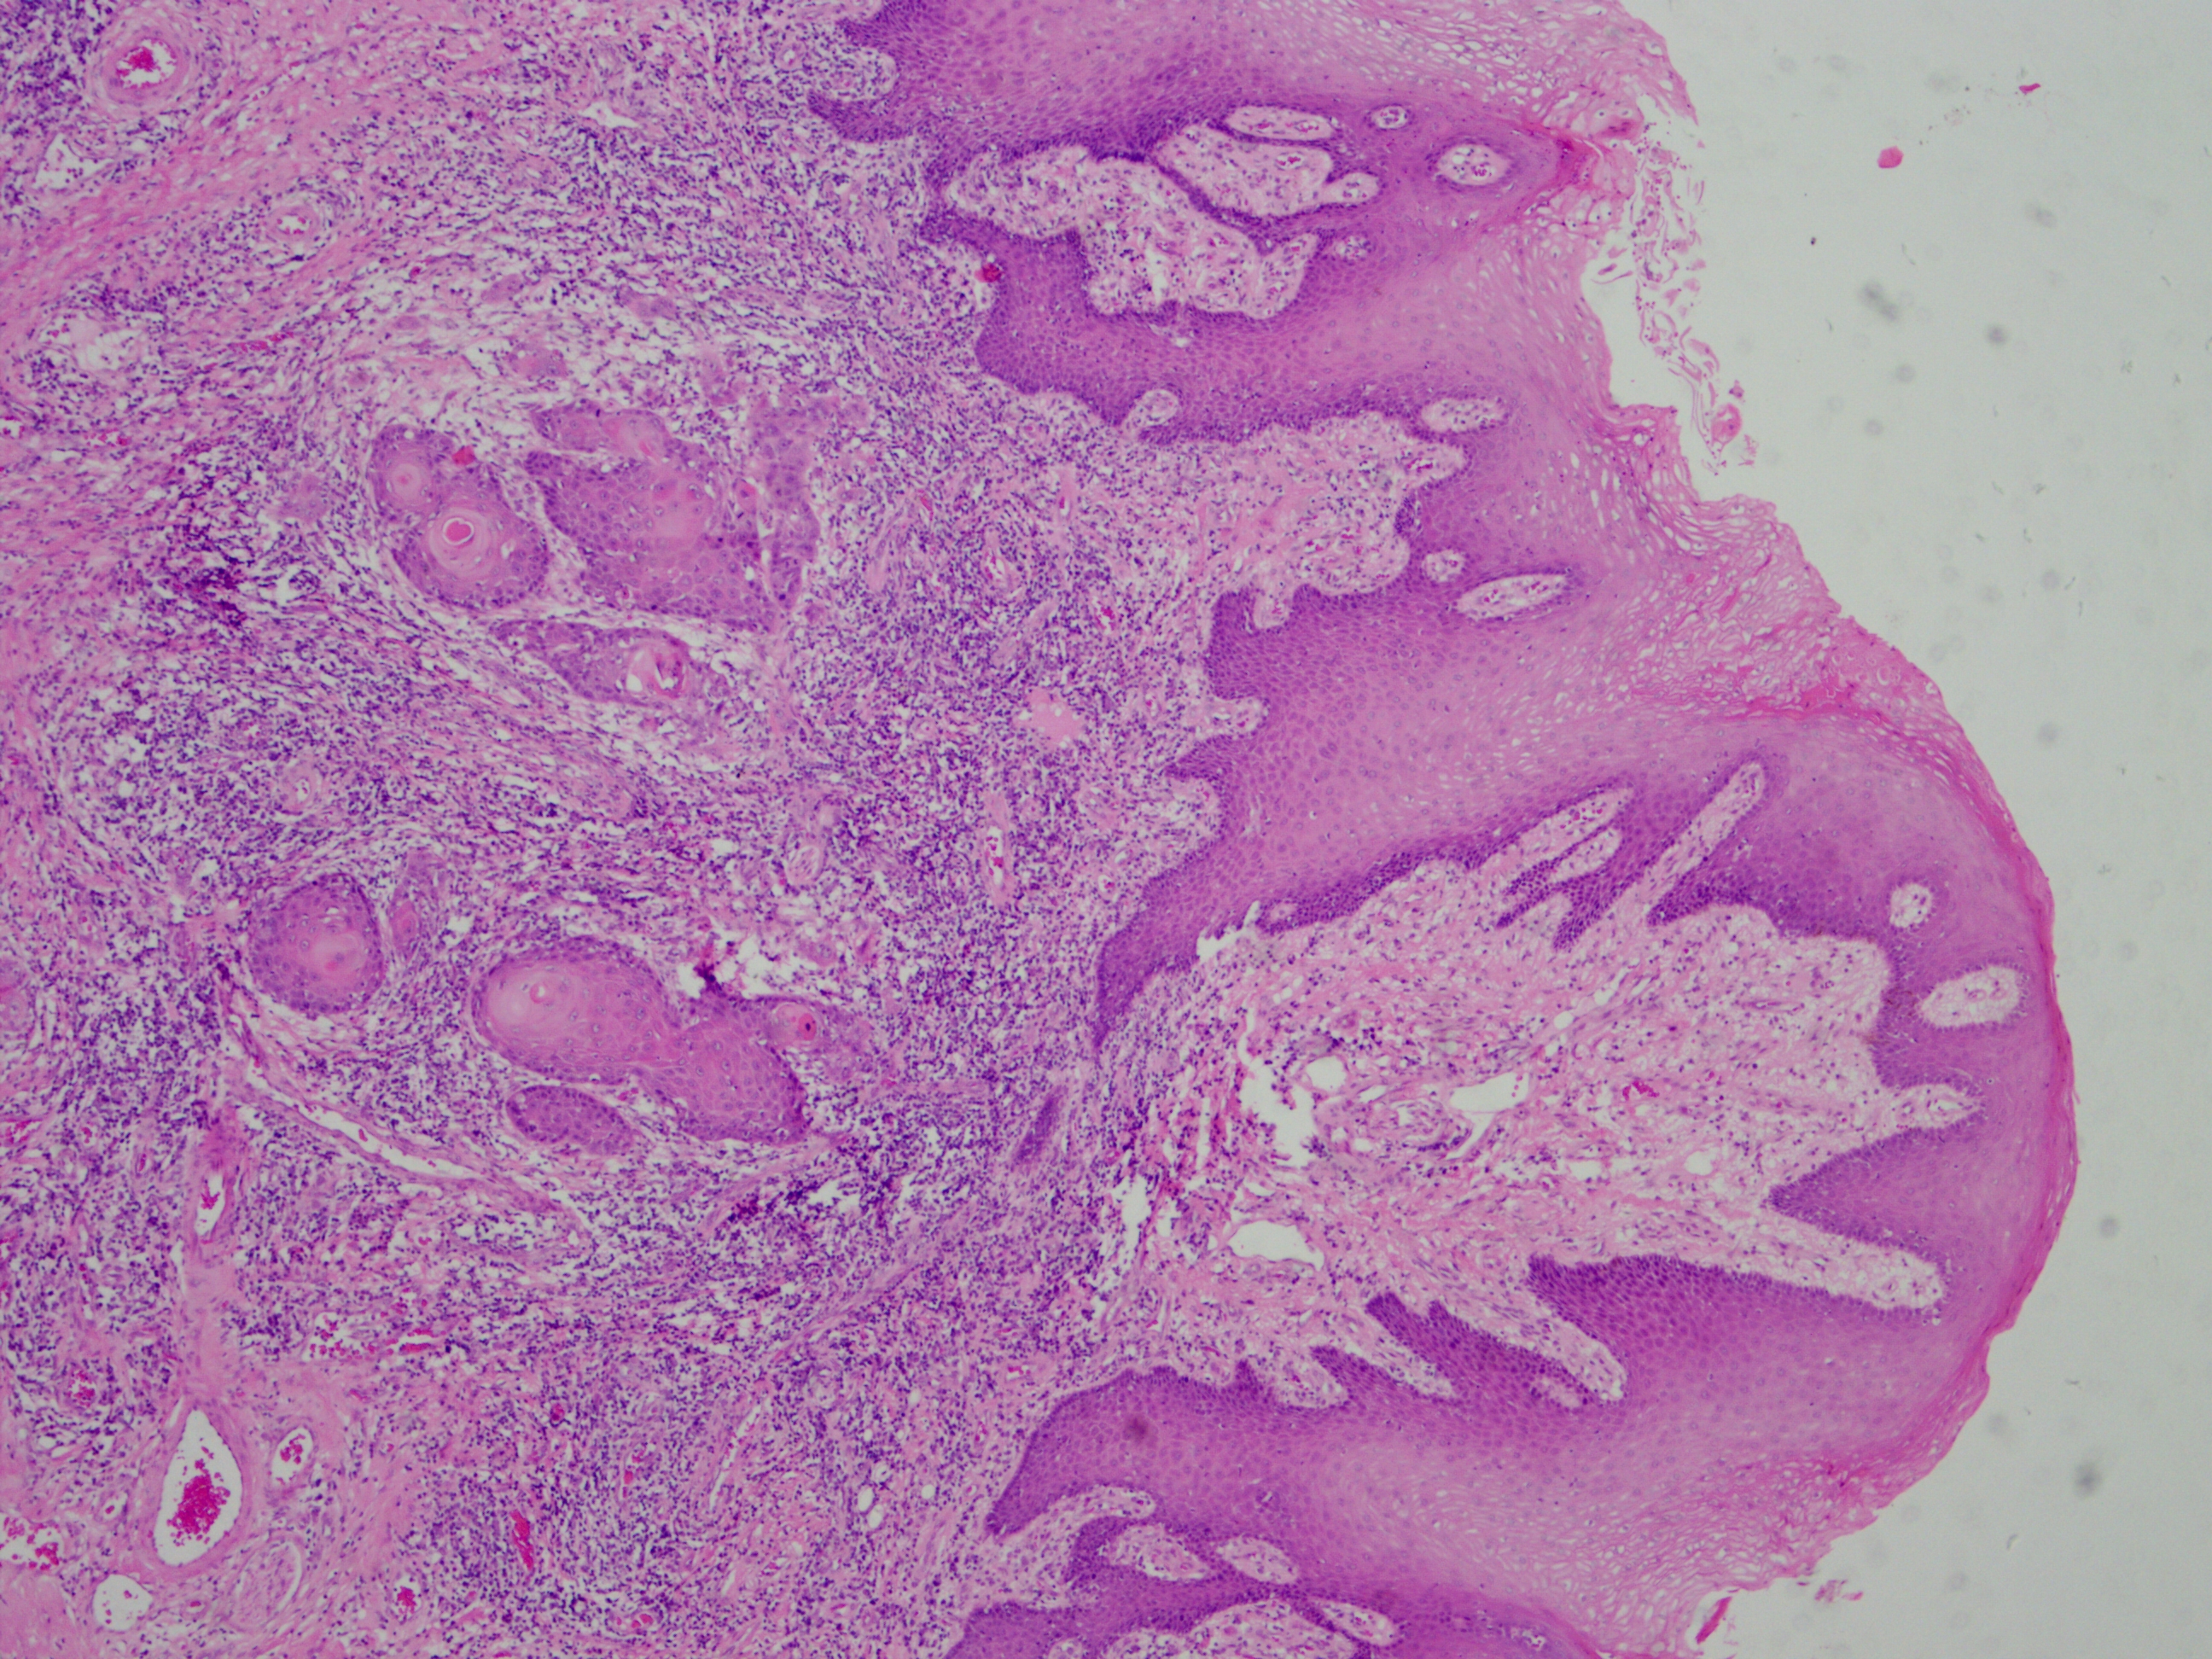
Figure 1. H&E, original magnification x40.
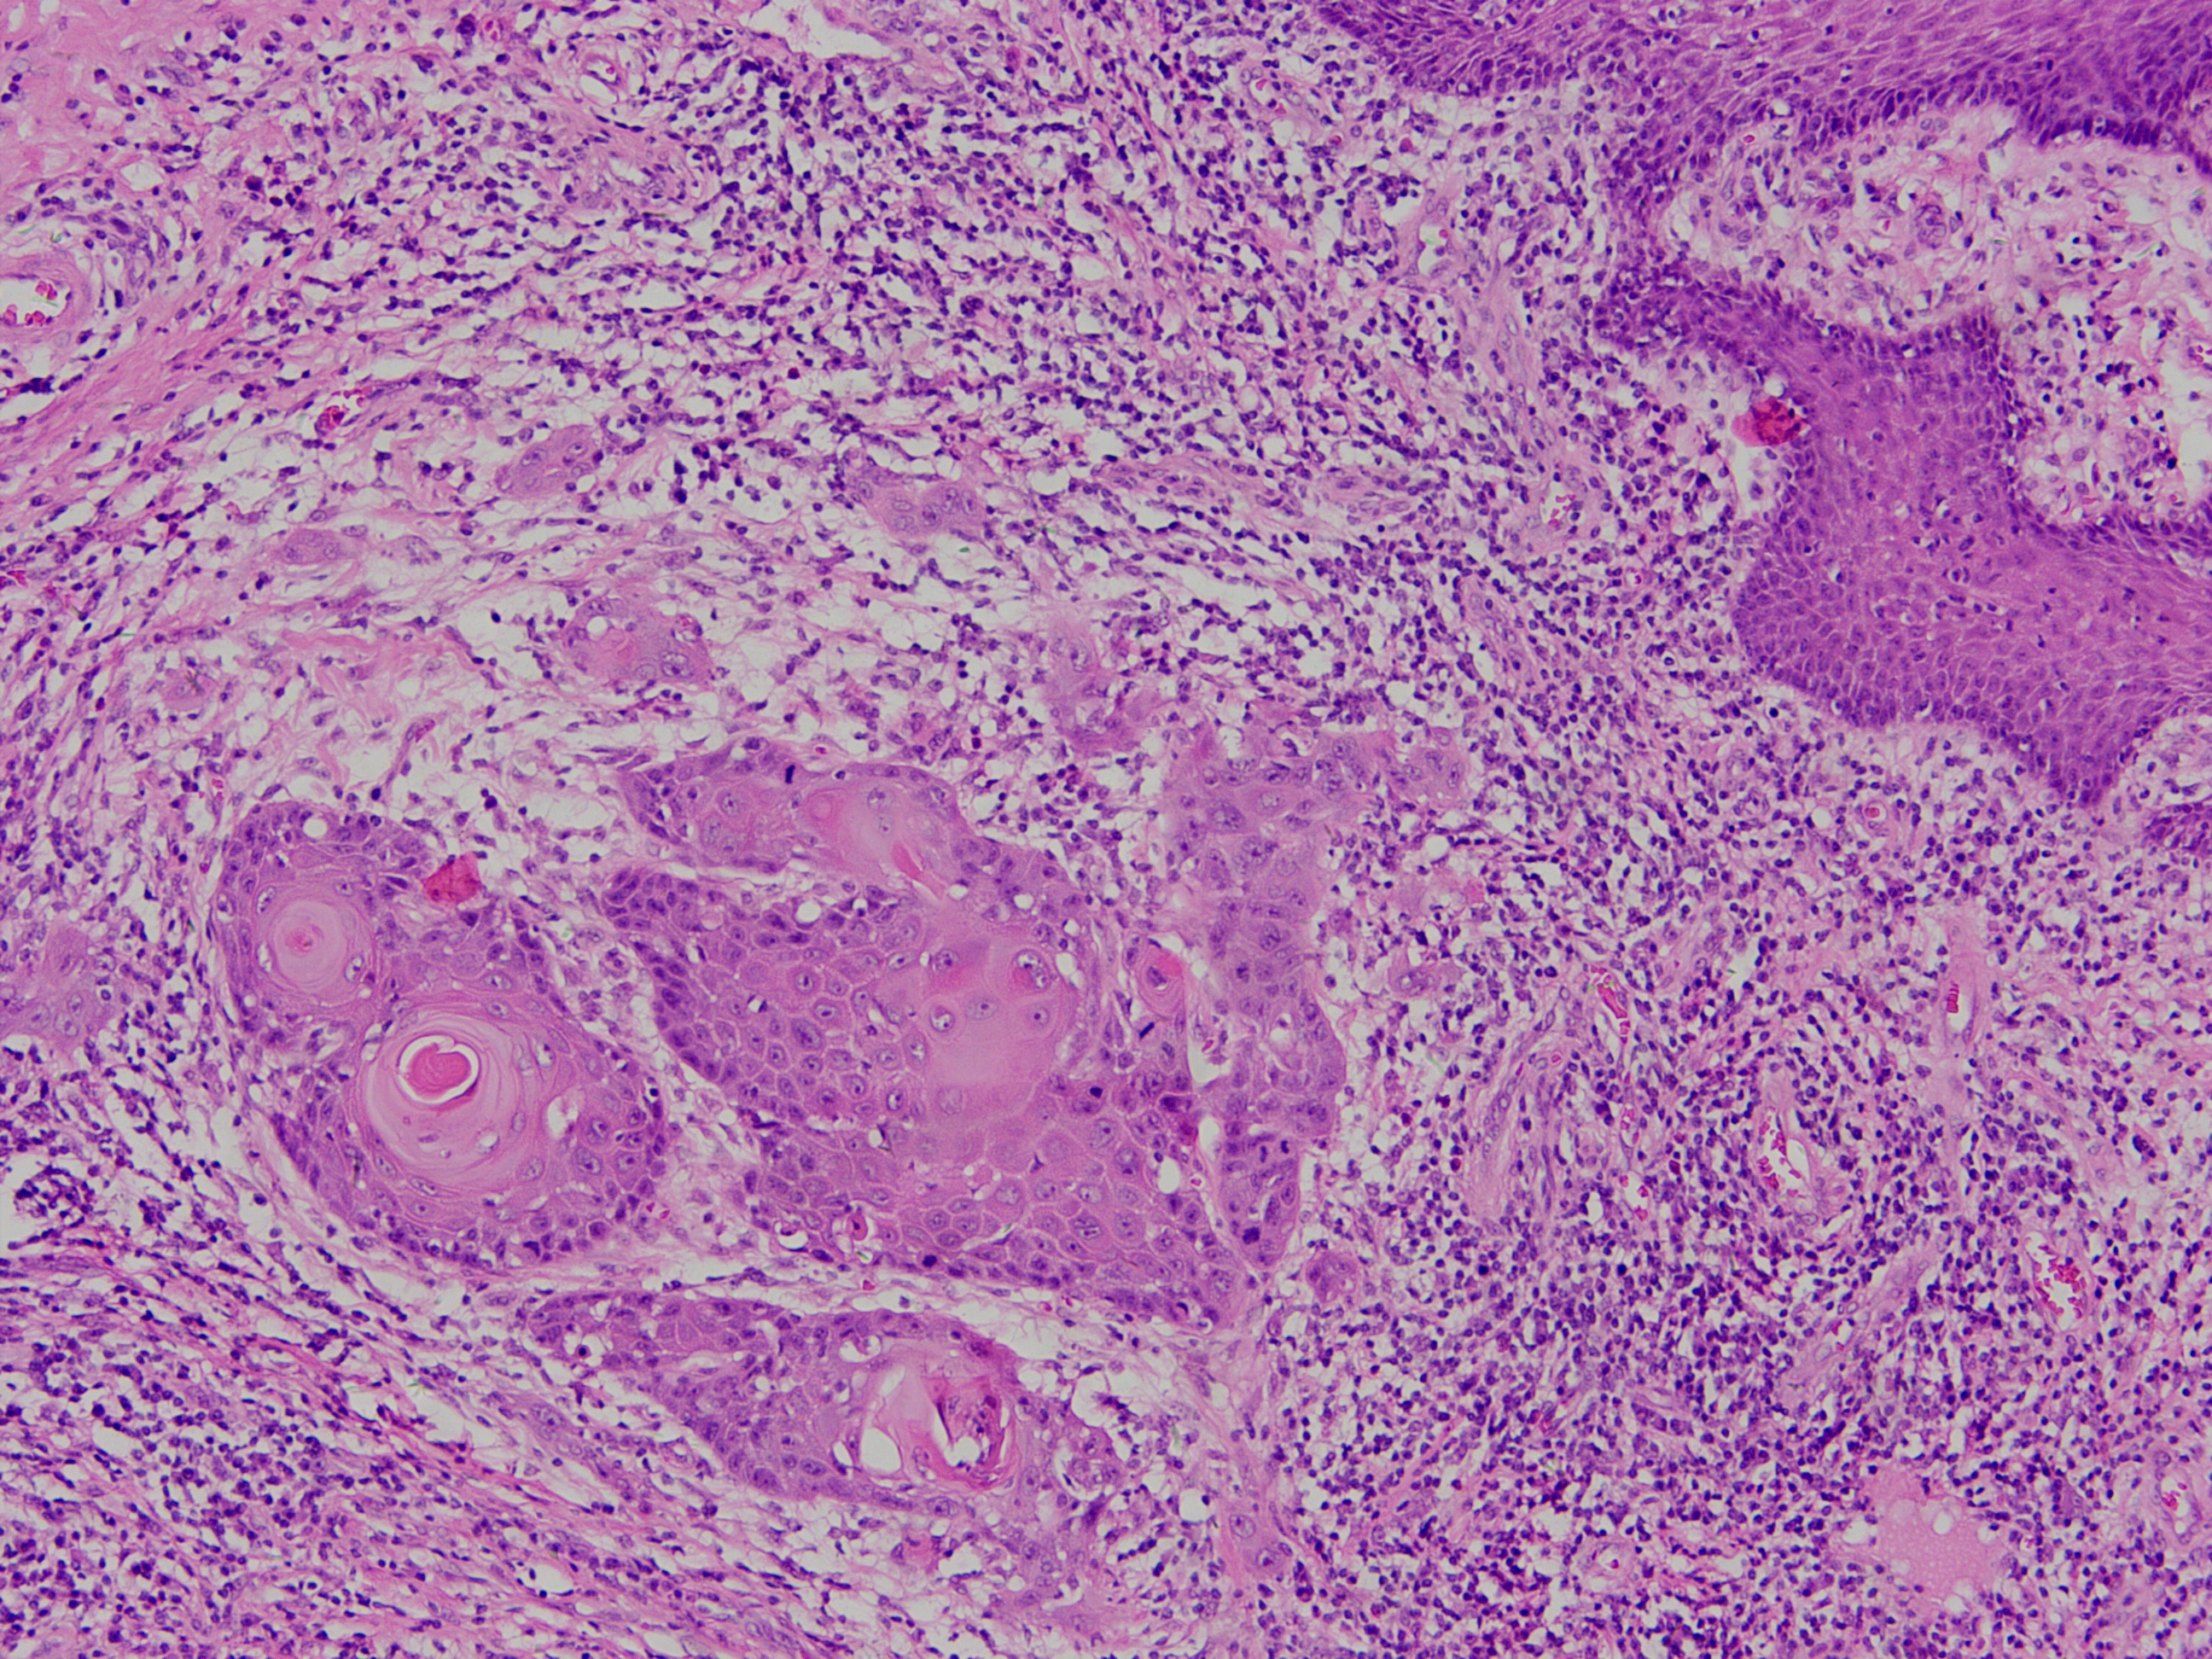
Figure 2. H&E, original magnification x100.
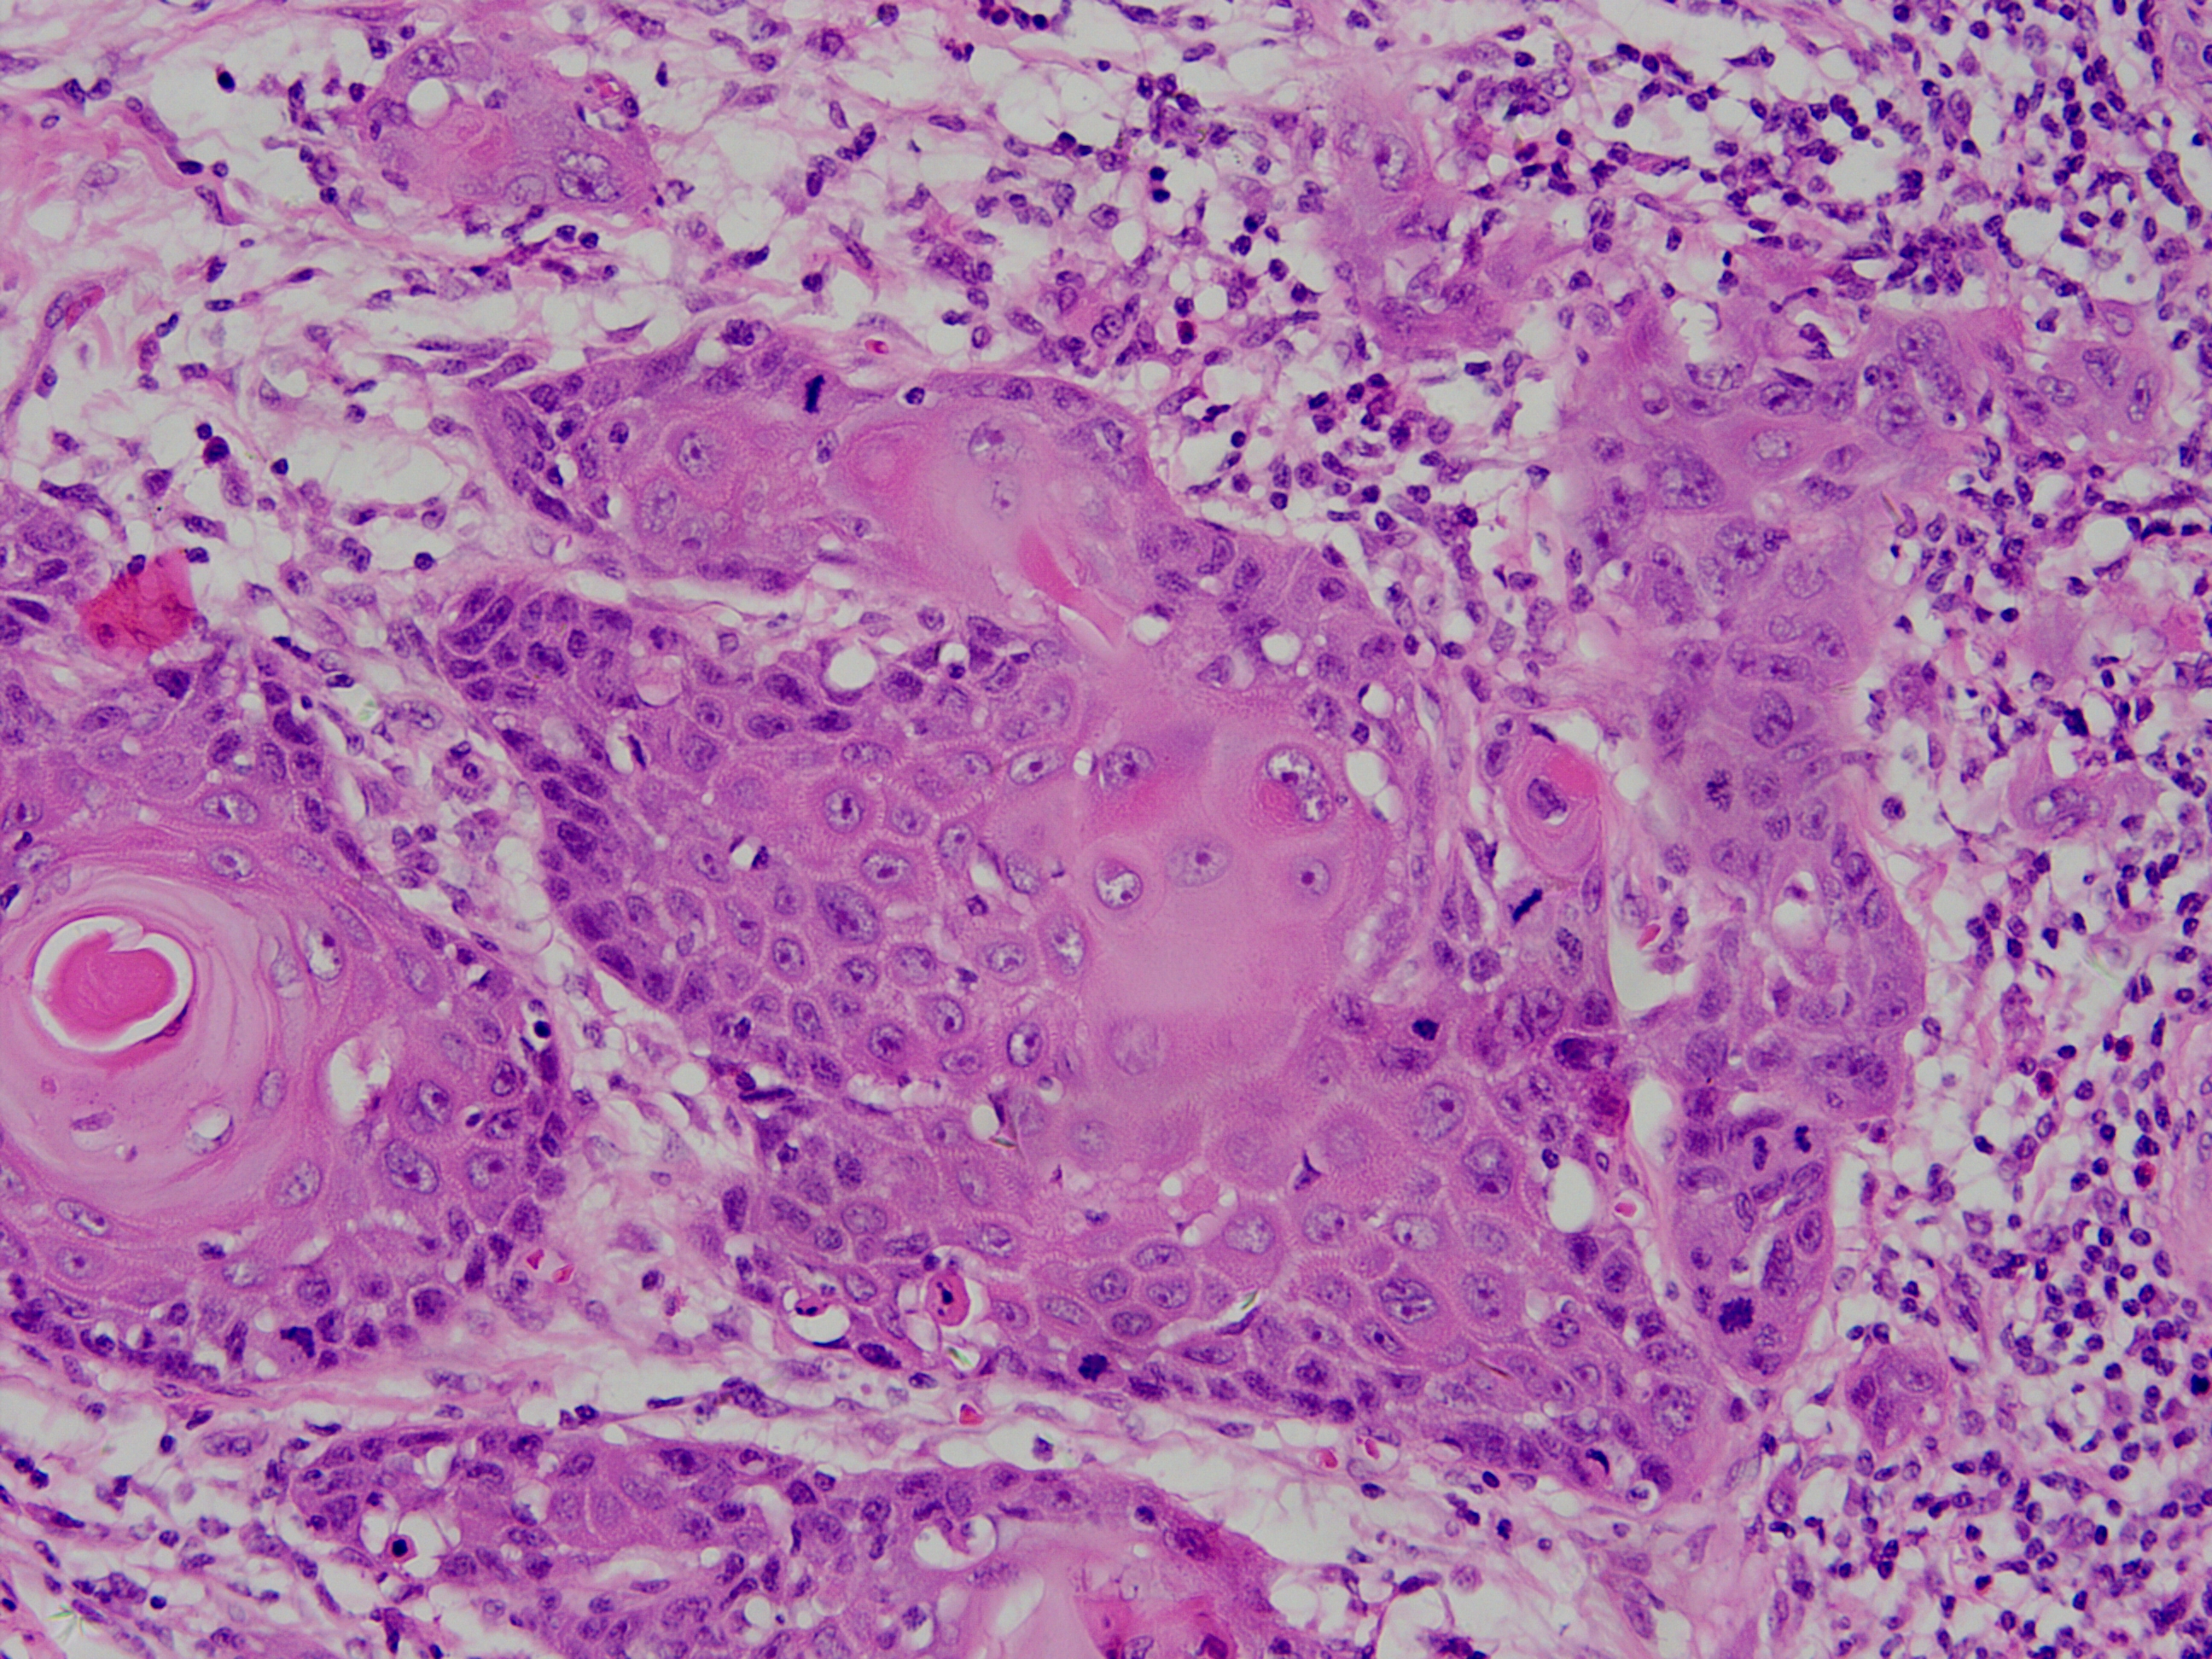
Figure 3. H&E, original magnification x200.
Histology of a lesion of the tongue (H&E). The pathologist photographed the lesion.
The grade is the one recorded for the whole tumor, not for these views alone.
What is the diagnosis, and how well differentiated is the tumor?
Well differentiated oral squamous cell carcinoma.